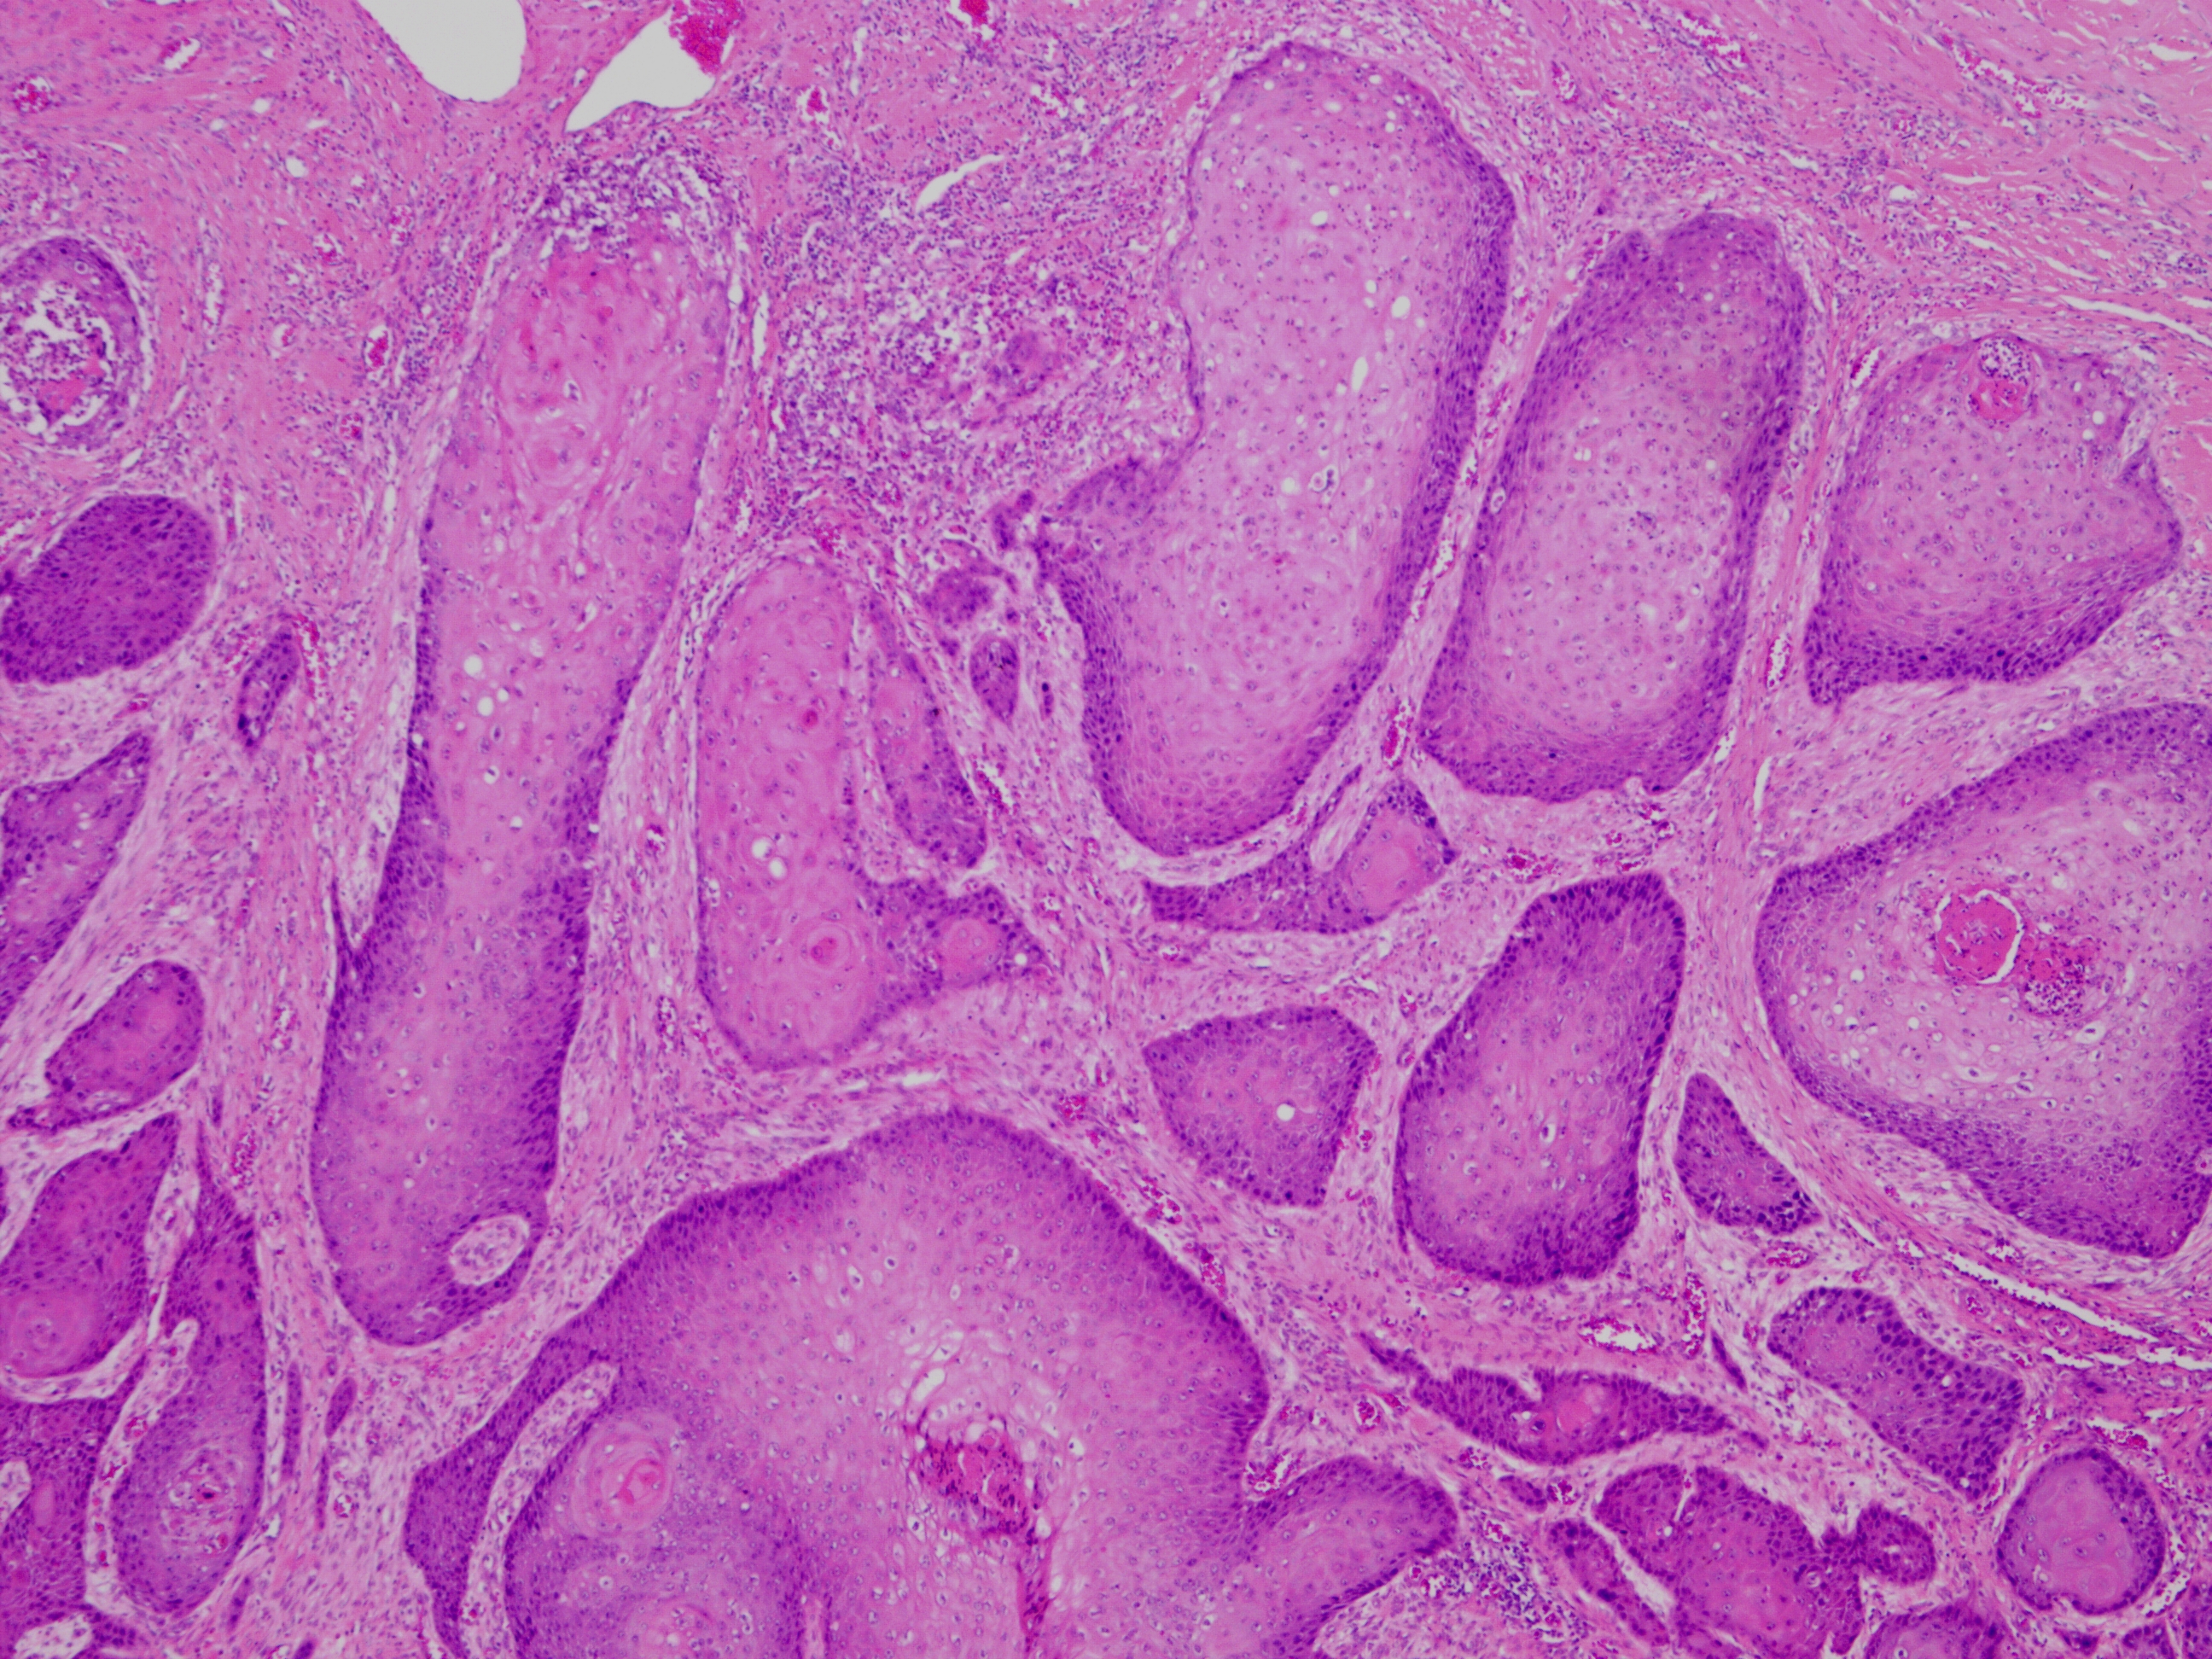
View 1: original magnification x40.
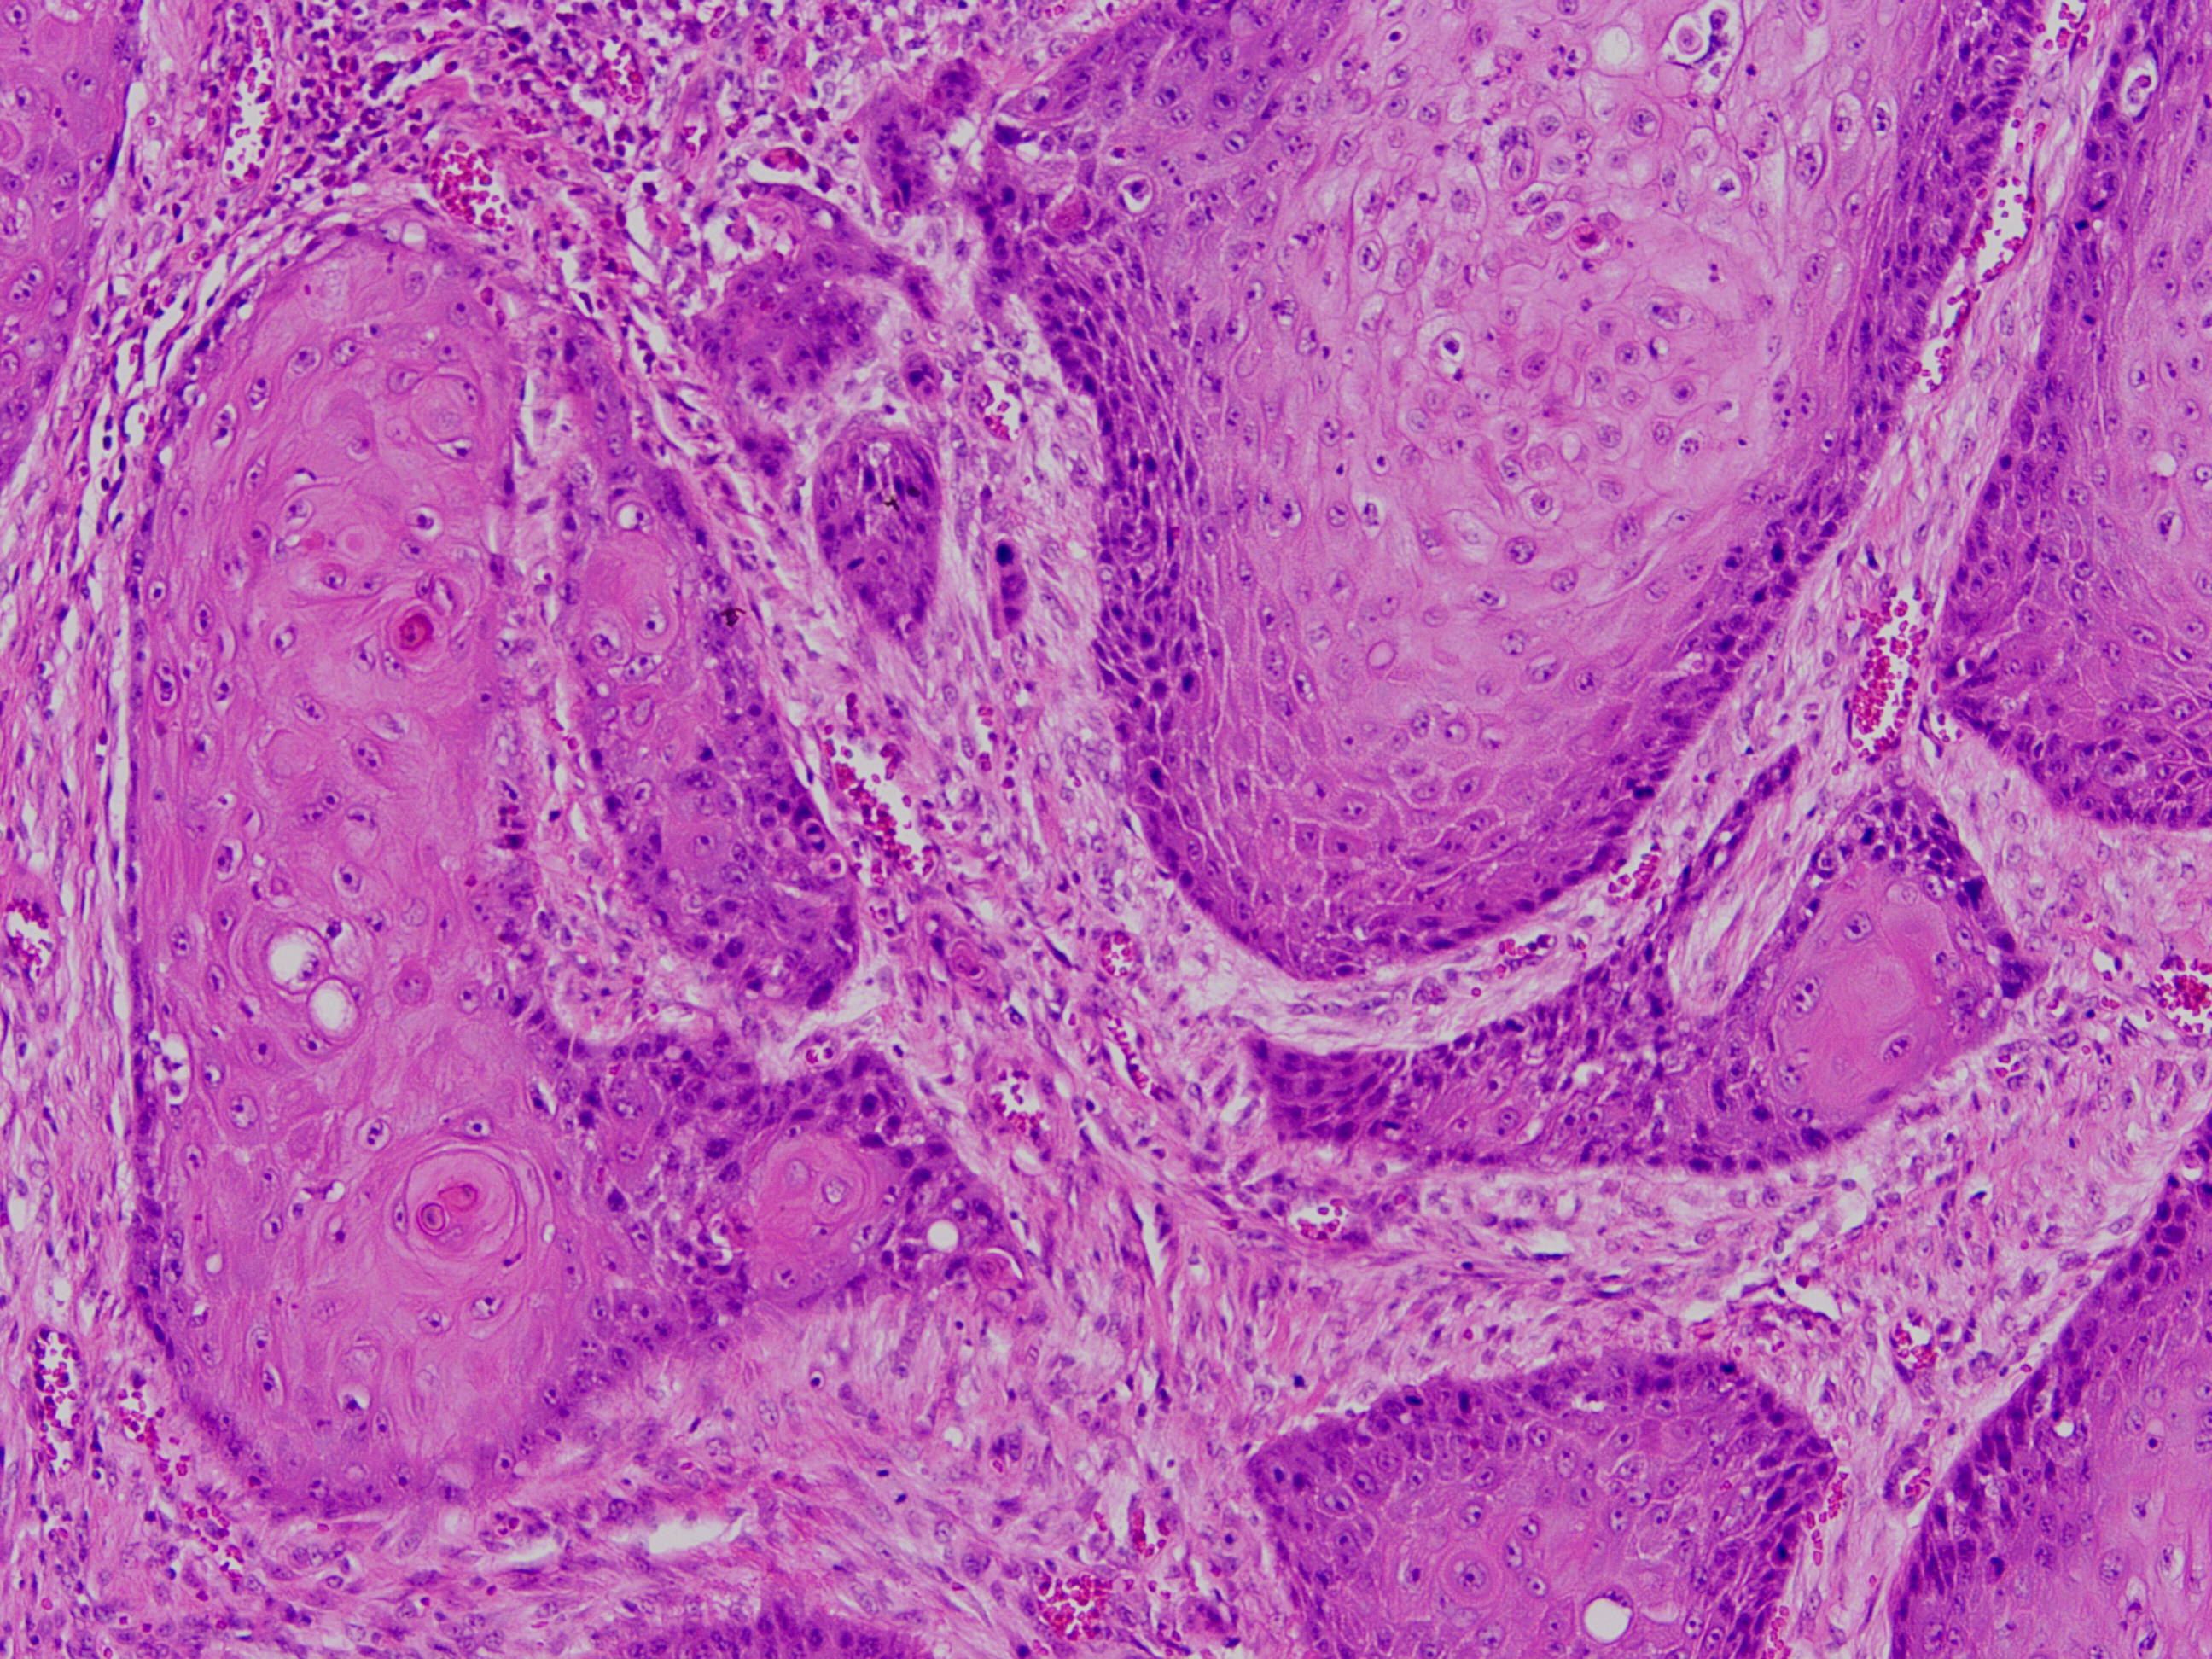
View 2: original magnification x100.
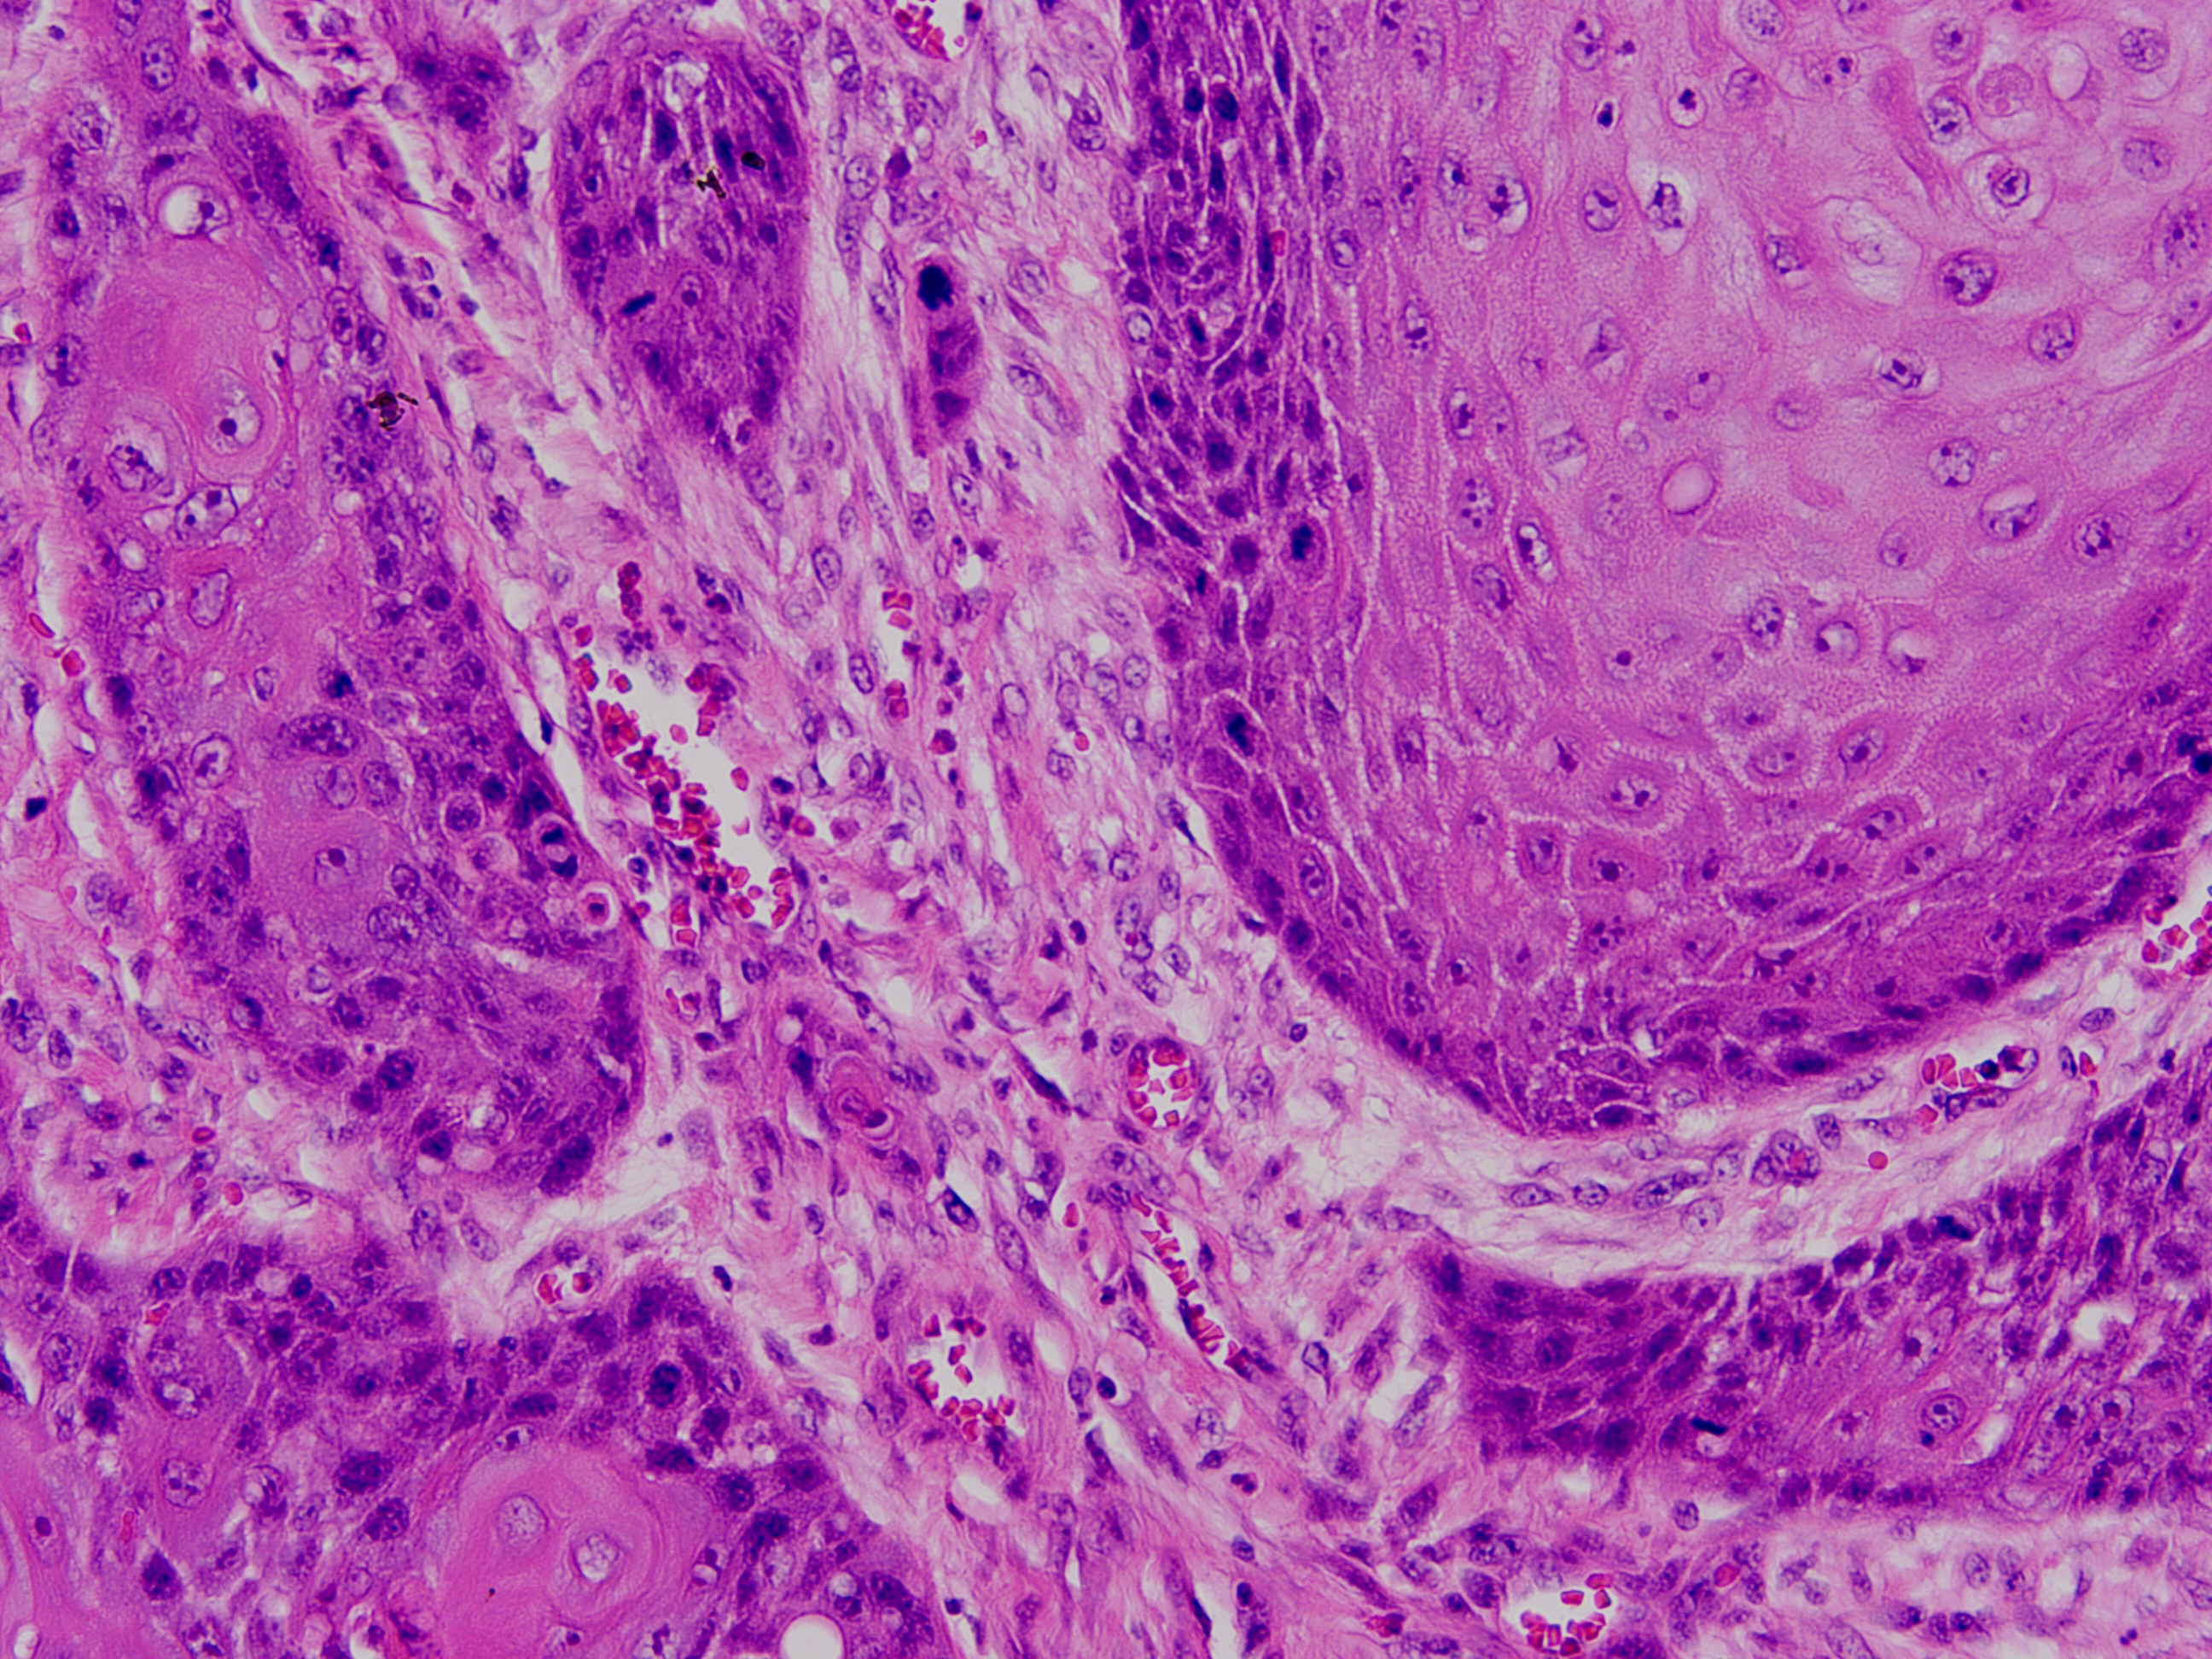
View 3: original magnification x200.
Histology of a lesion of the tongue (H&E). The pathologist photographed the central part of the tumor.
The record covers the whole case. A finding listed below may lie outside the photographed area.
Diagnosis: oral squamous cell carcinoma
Differentiation: moderately differentiated
Perineural invasion (PNI): not recorded
Intravascular tumor emboli: not recorded
Metastasis to head and neck lymph nodes: not recorded
Surgical margin: clear of tumor